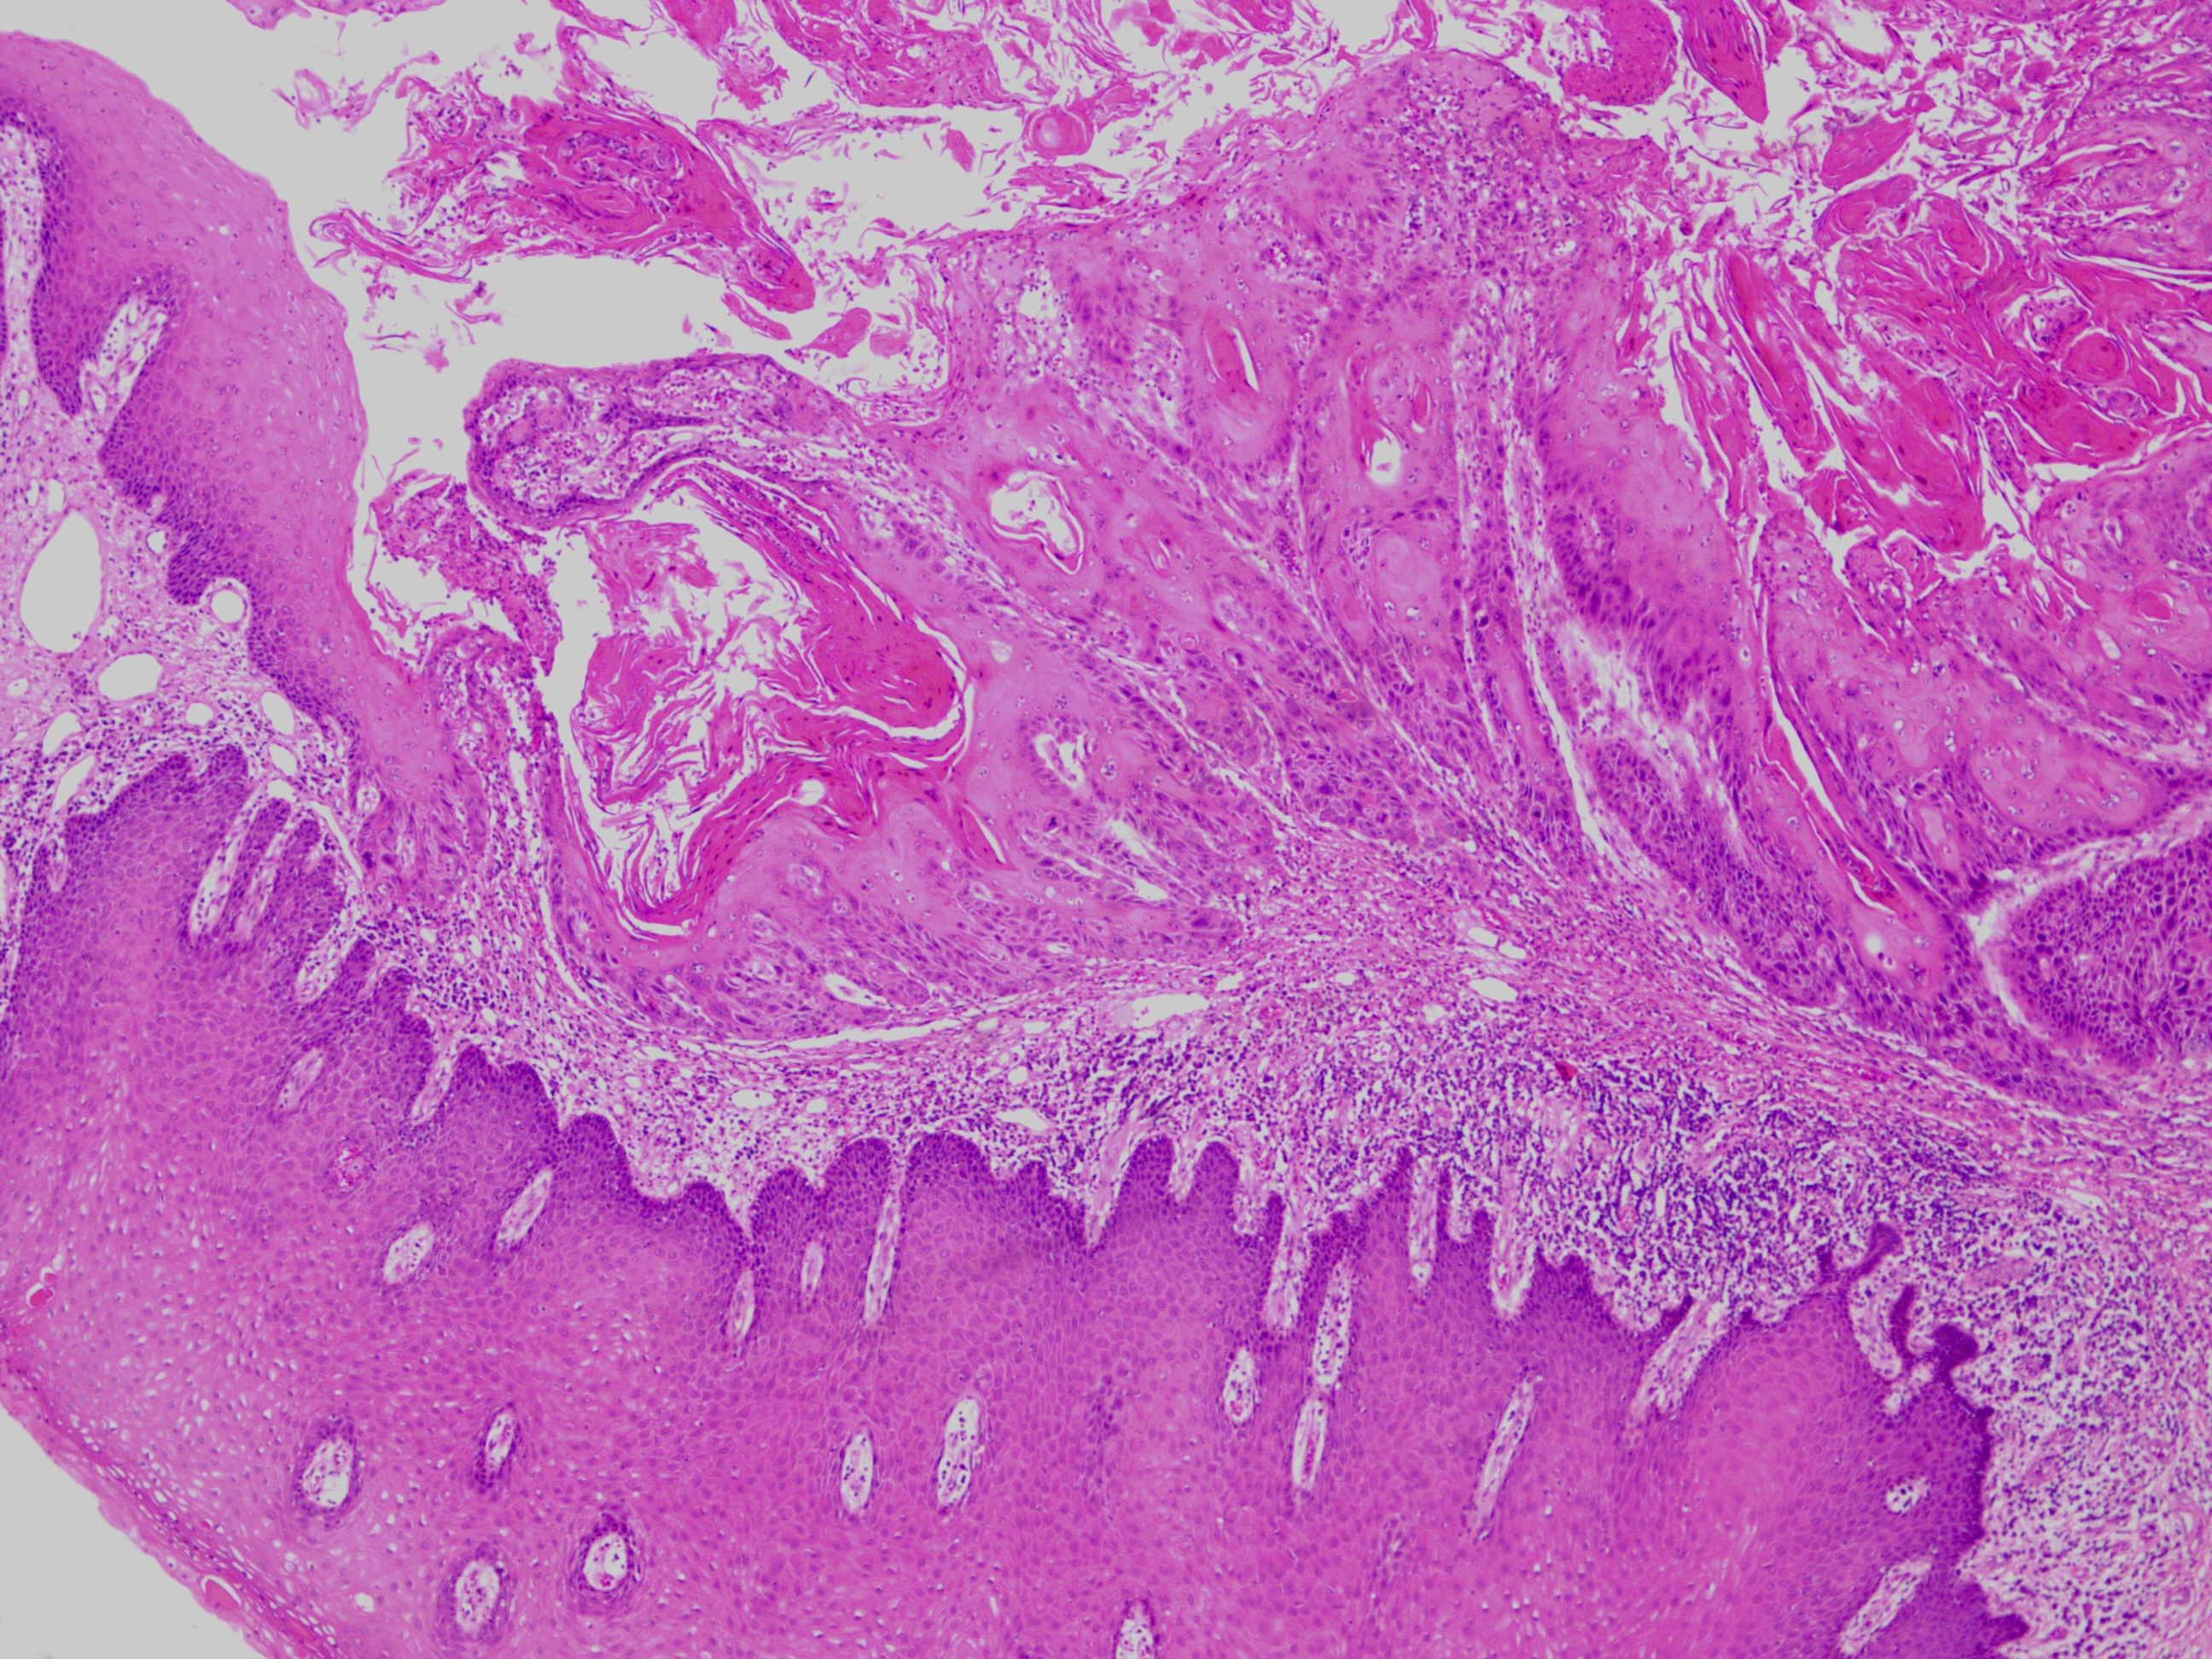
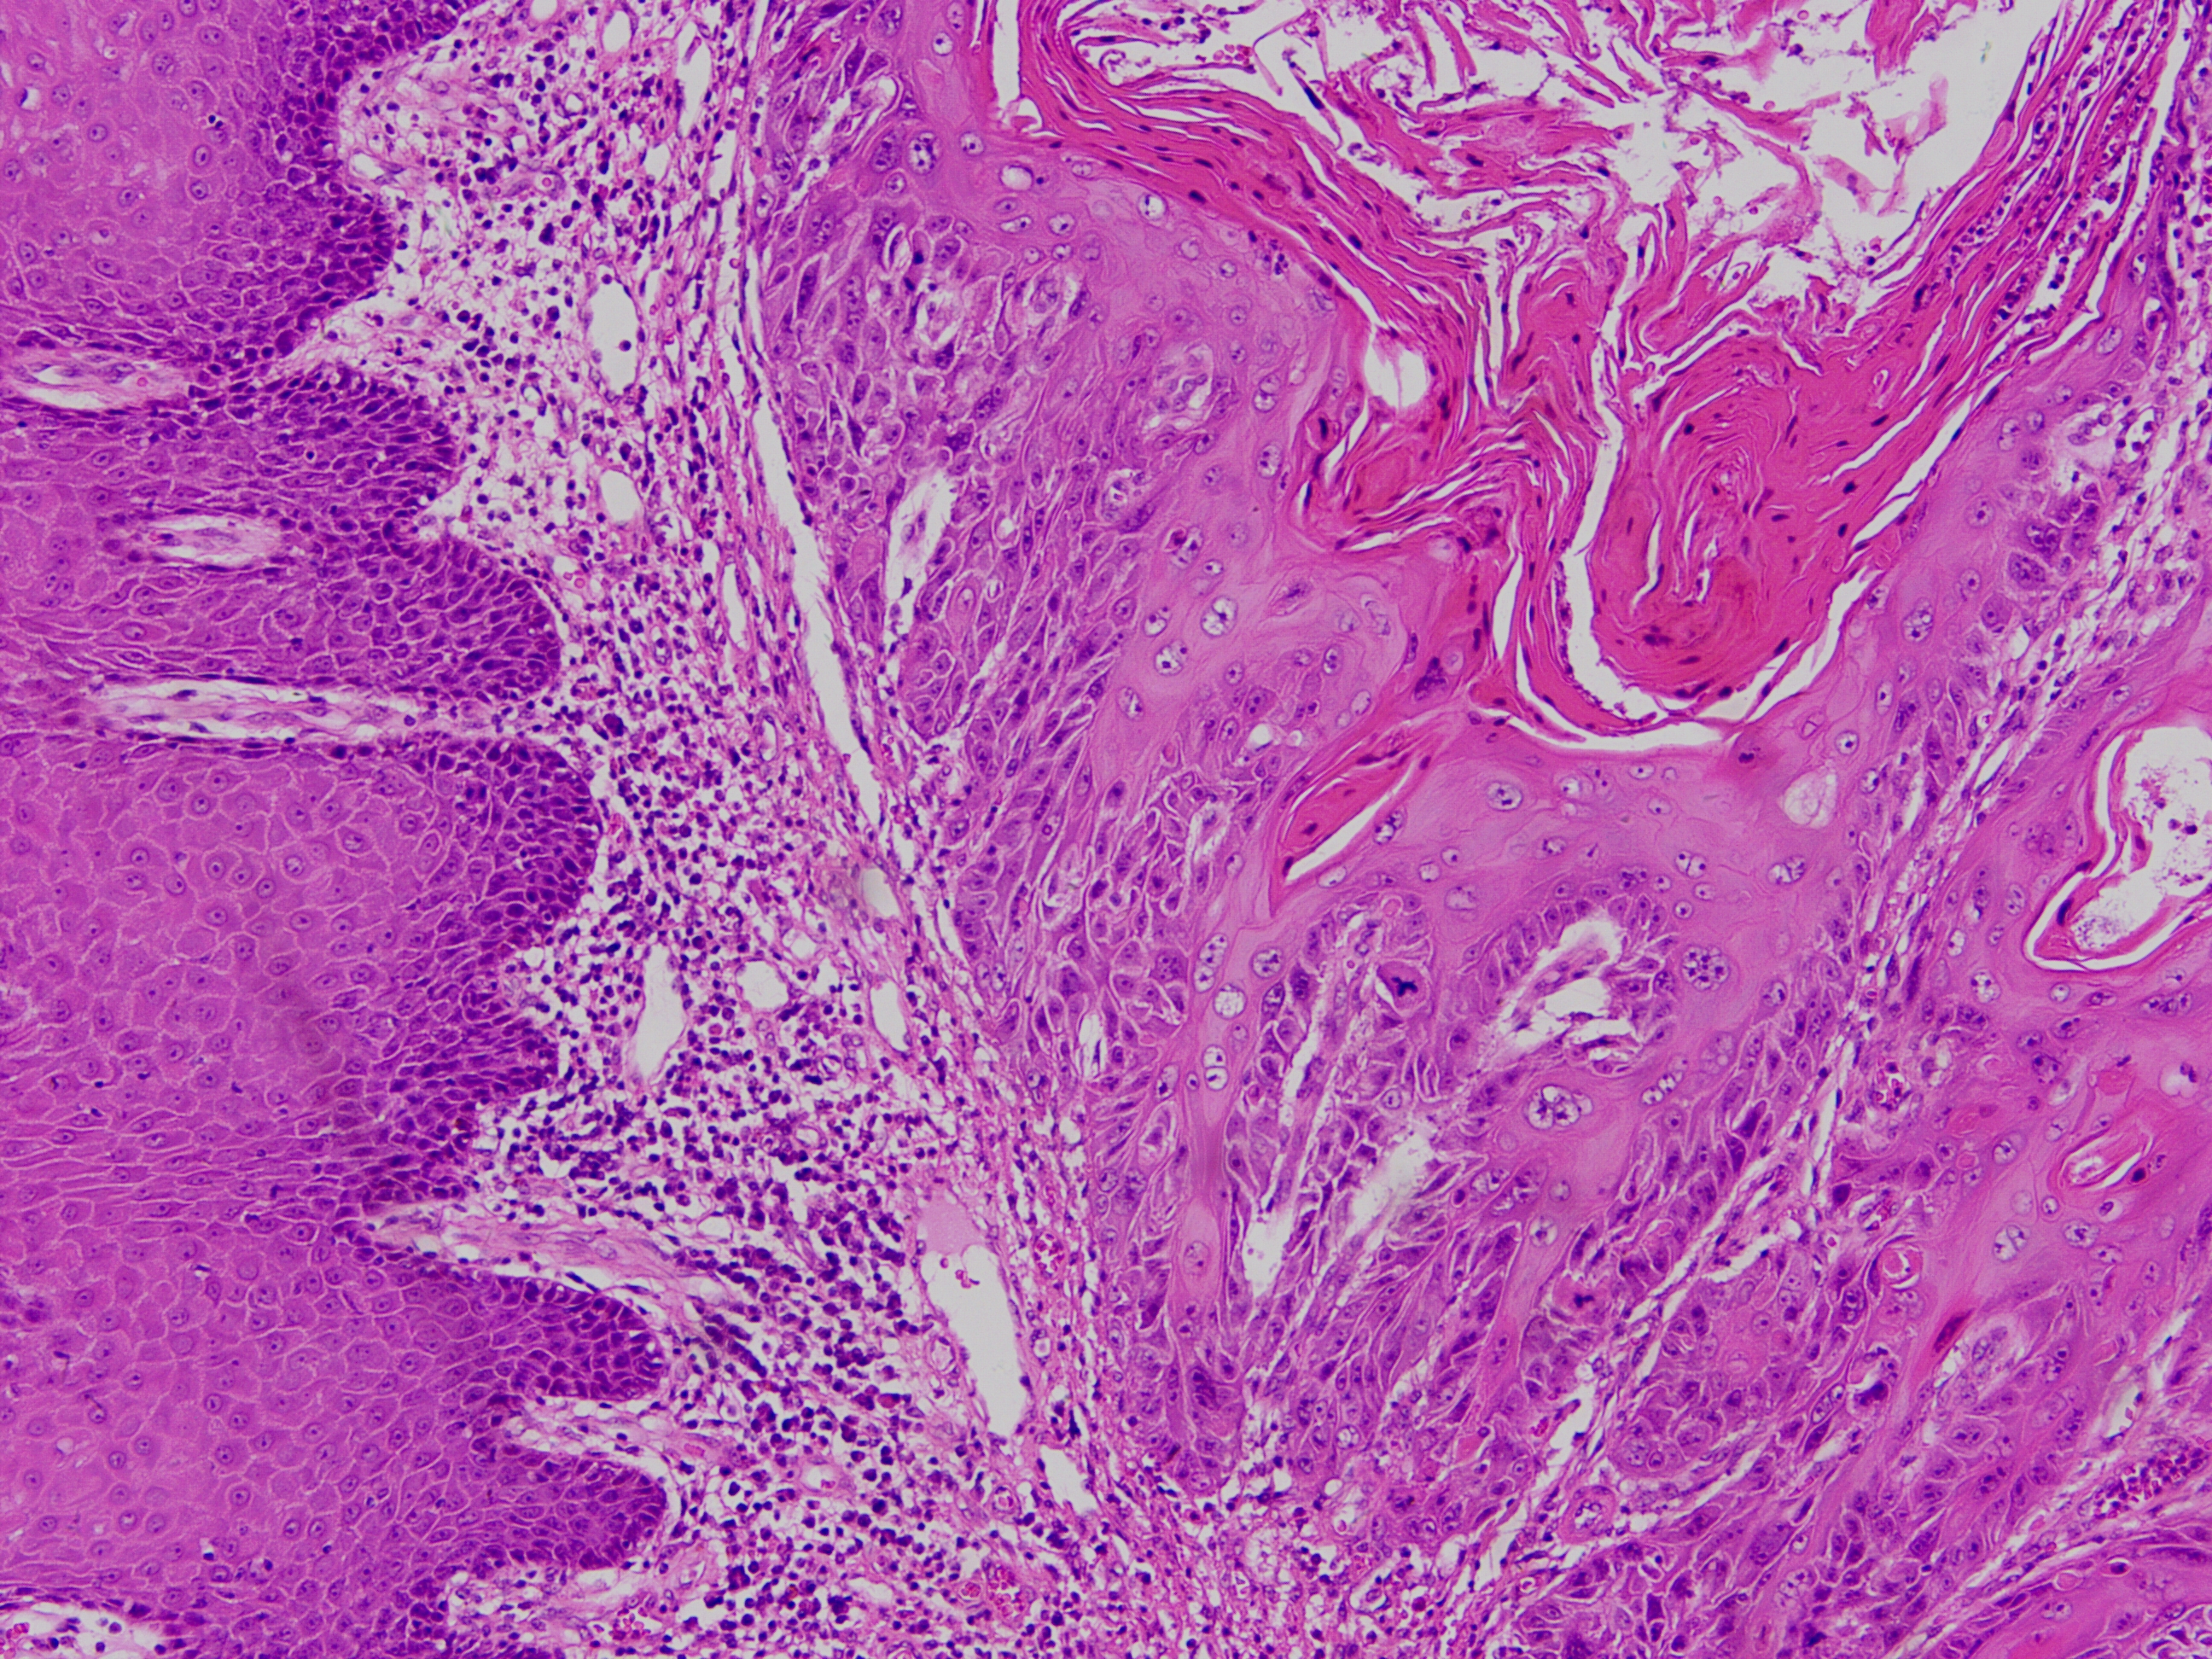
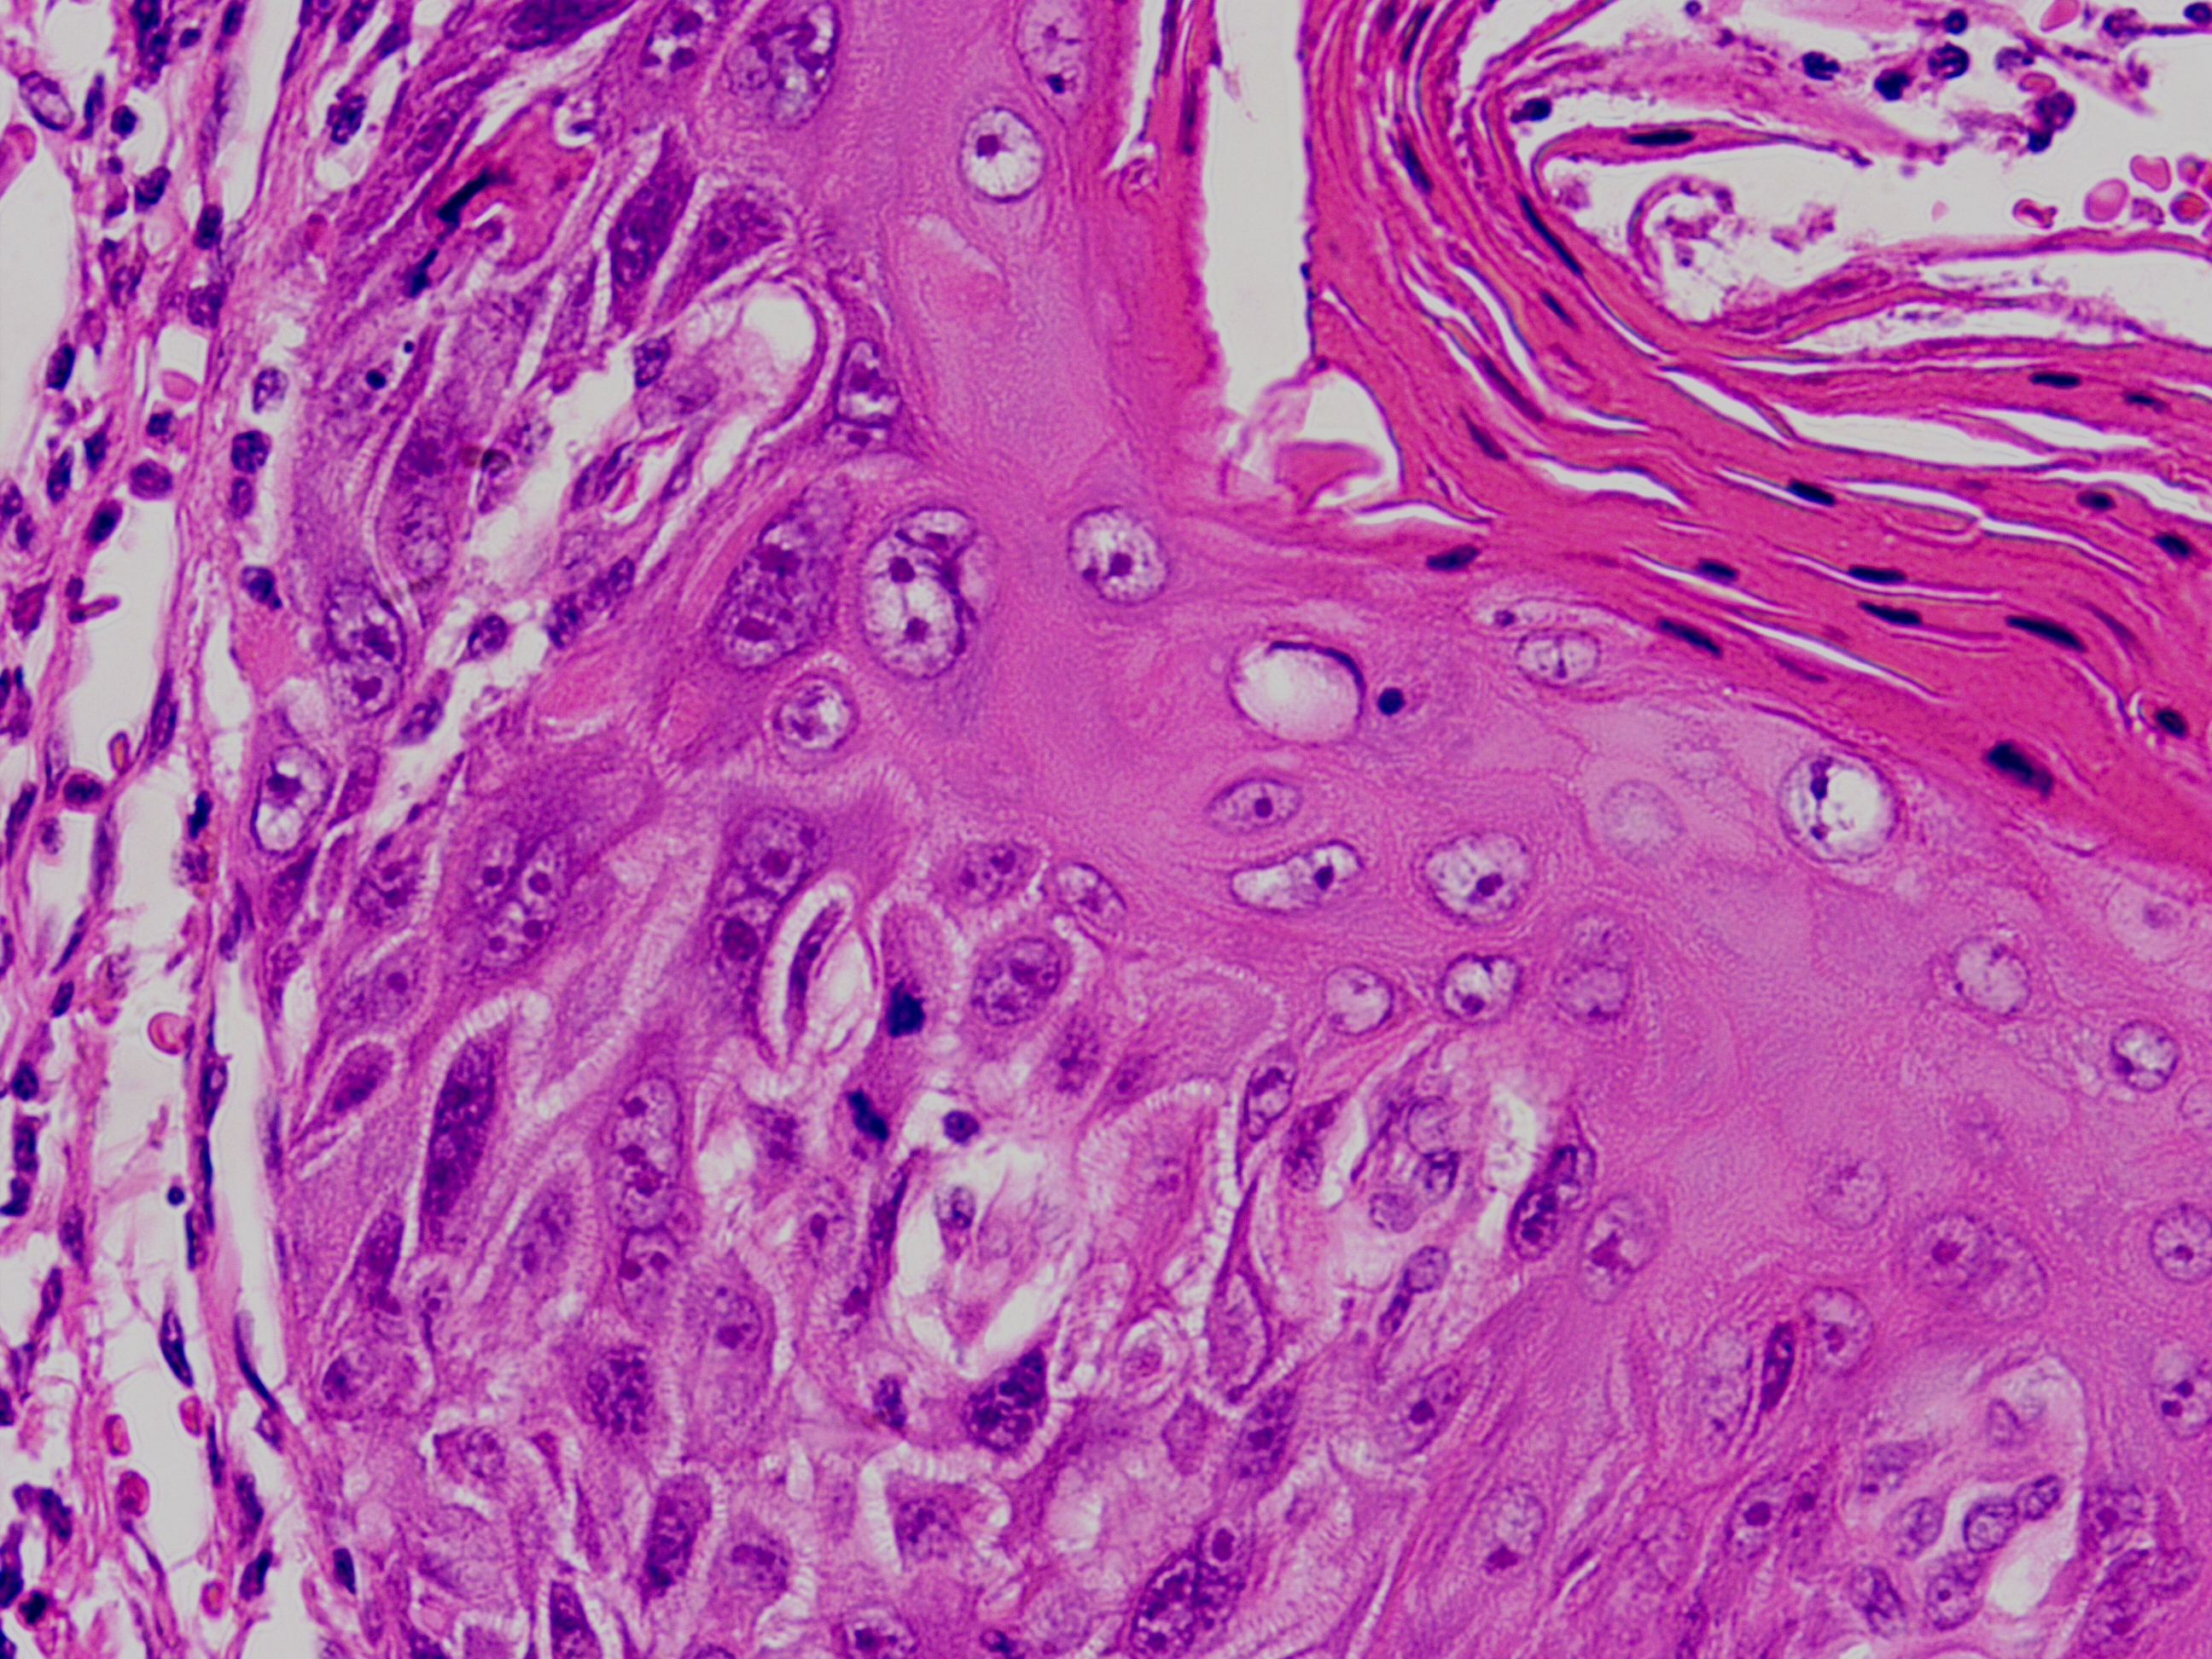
Hematoxylin and eosin section from the gingiva or jaw, with the tumor photographed through the microscope.
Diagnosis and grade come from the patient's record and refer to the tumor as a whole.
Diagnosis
Oral squamous cell carcinoma, well differentiated.